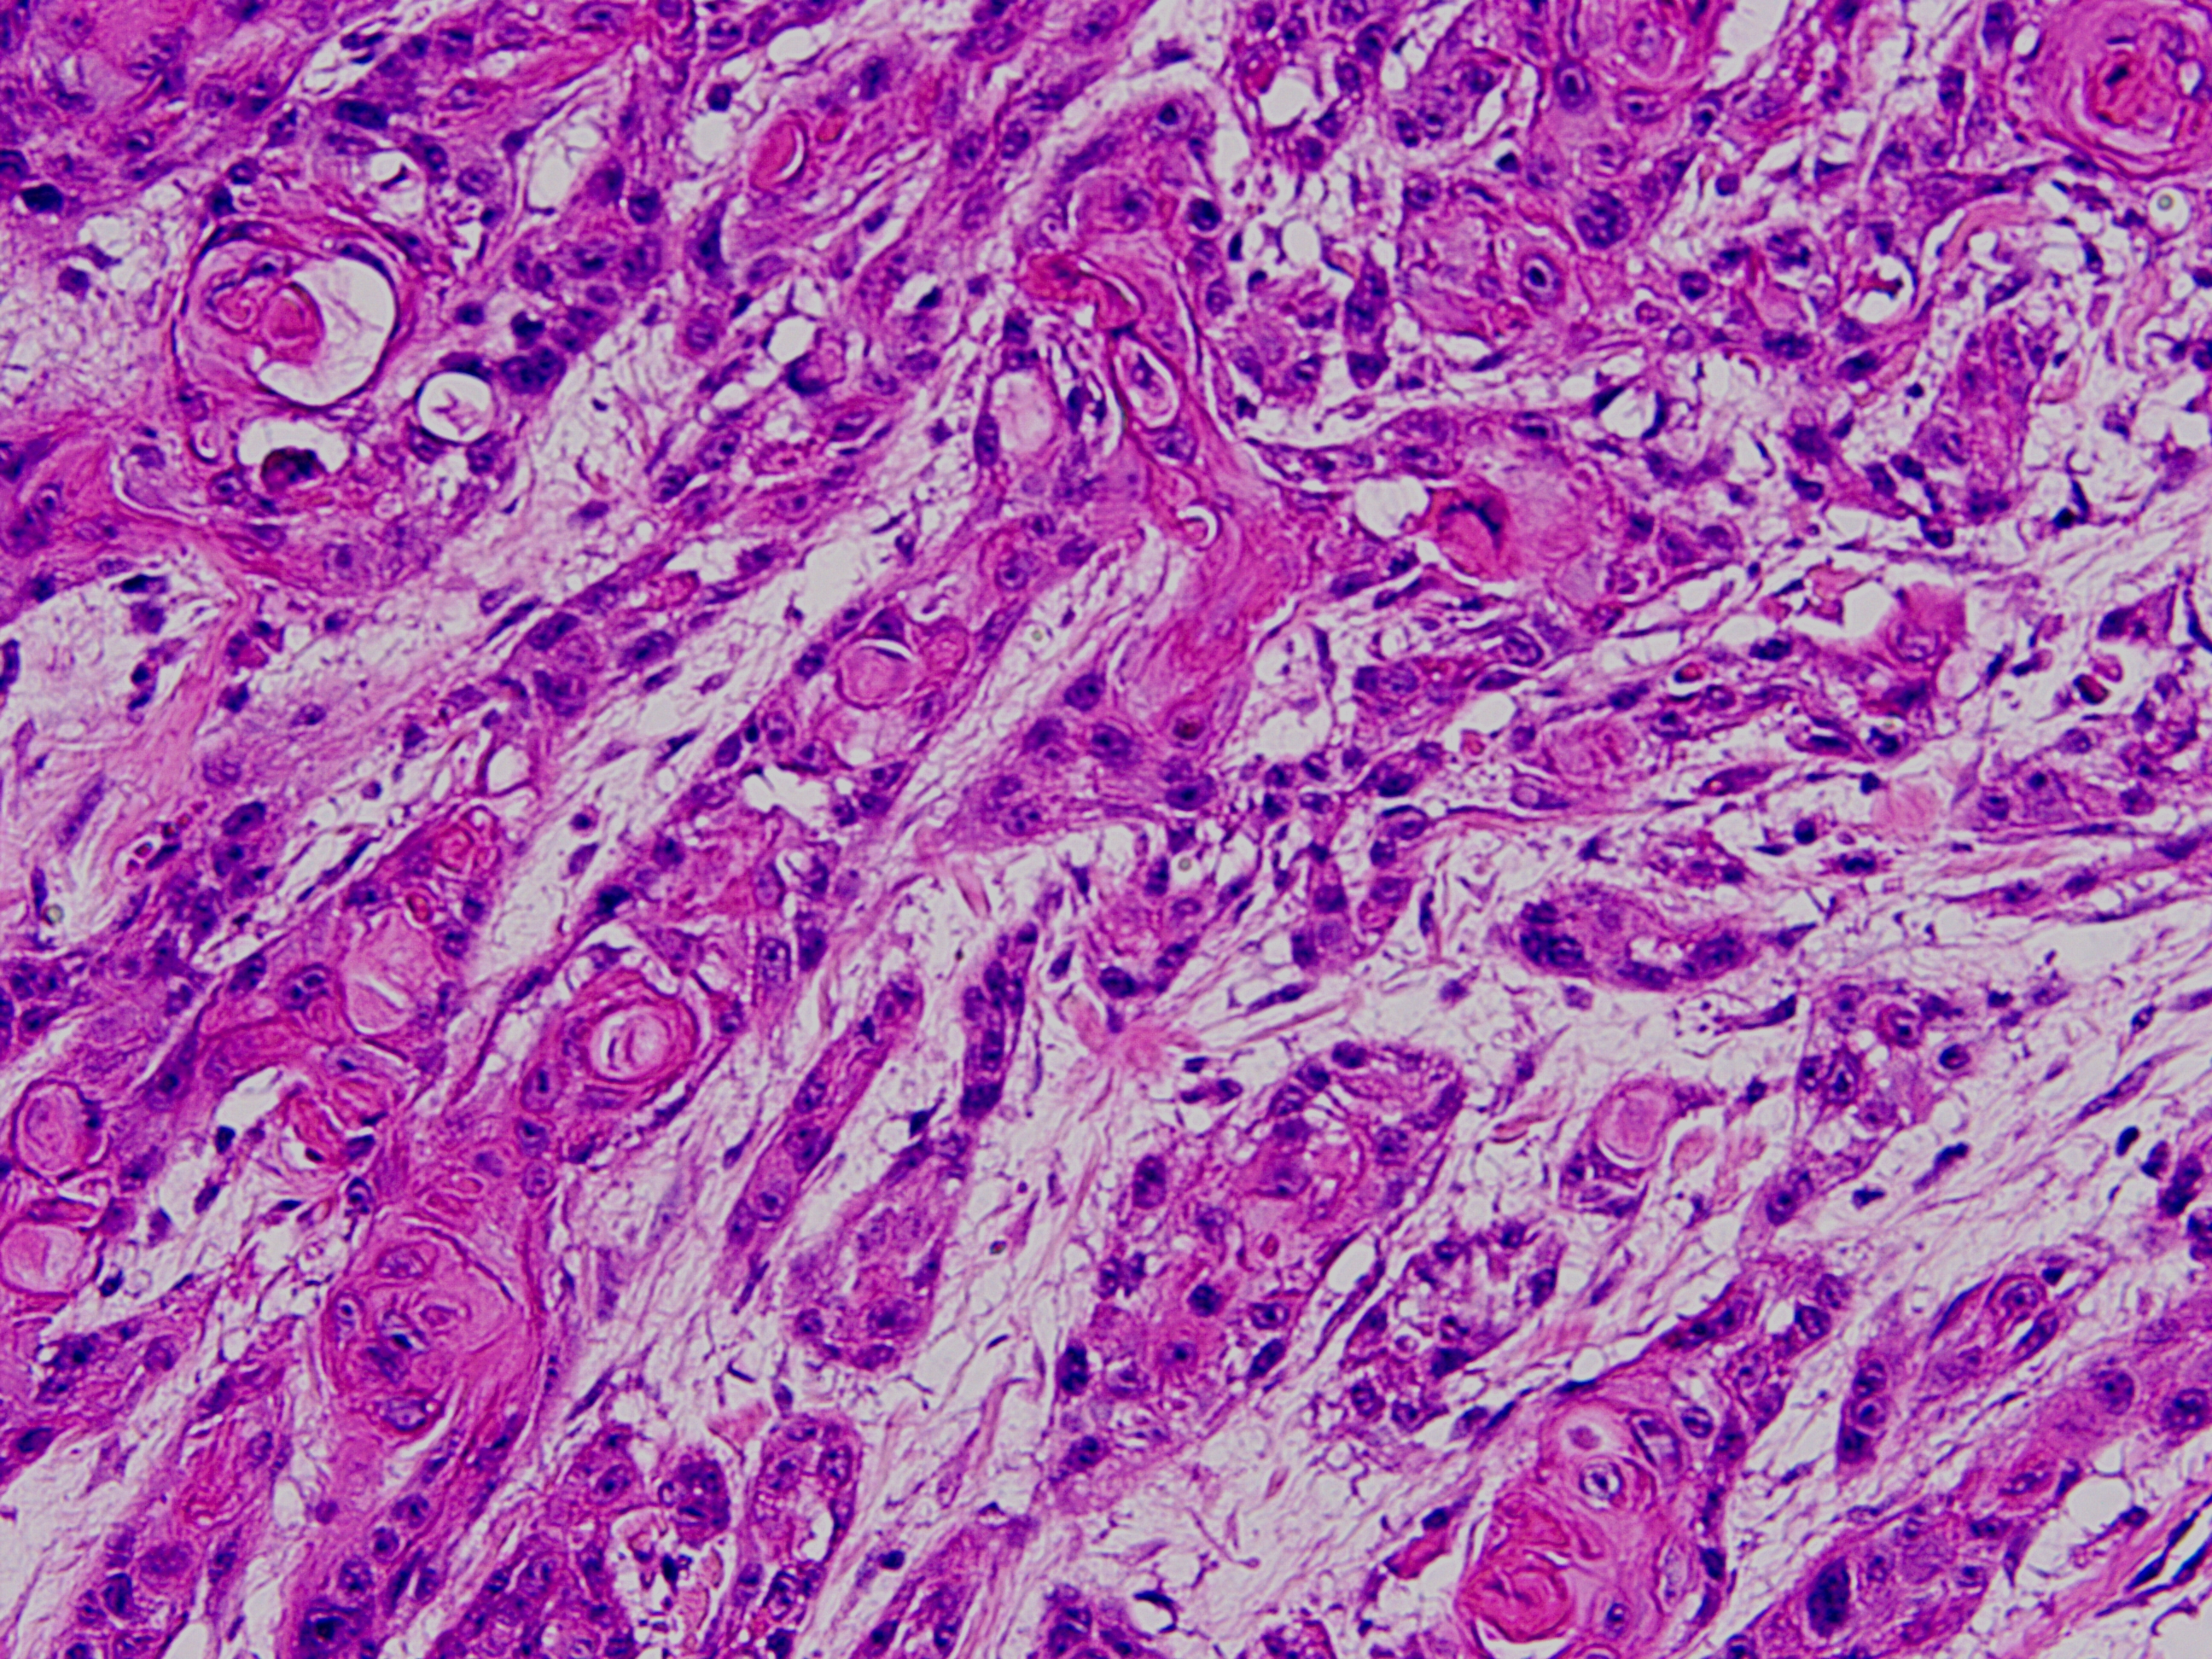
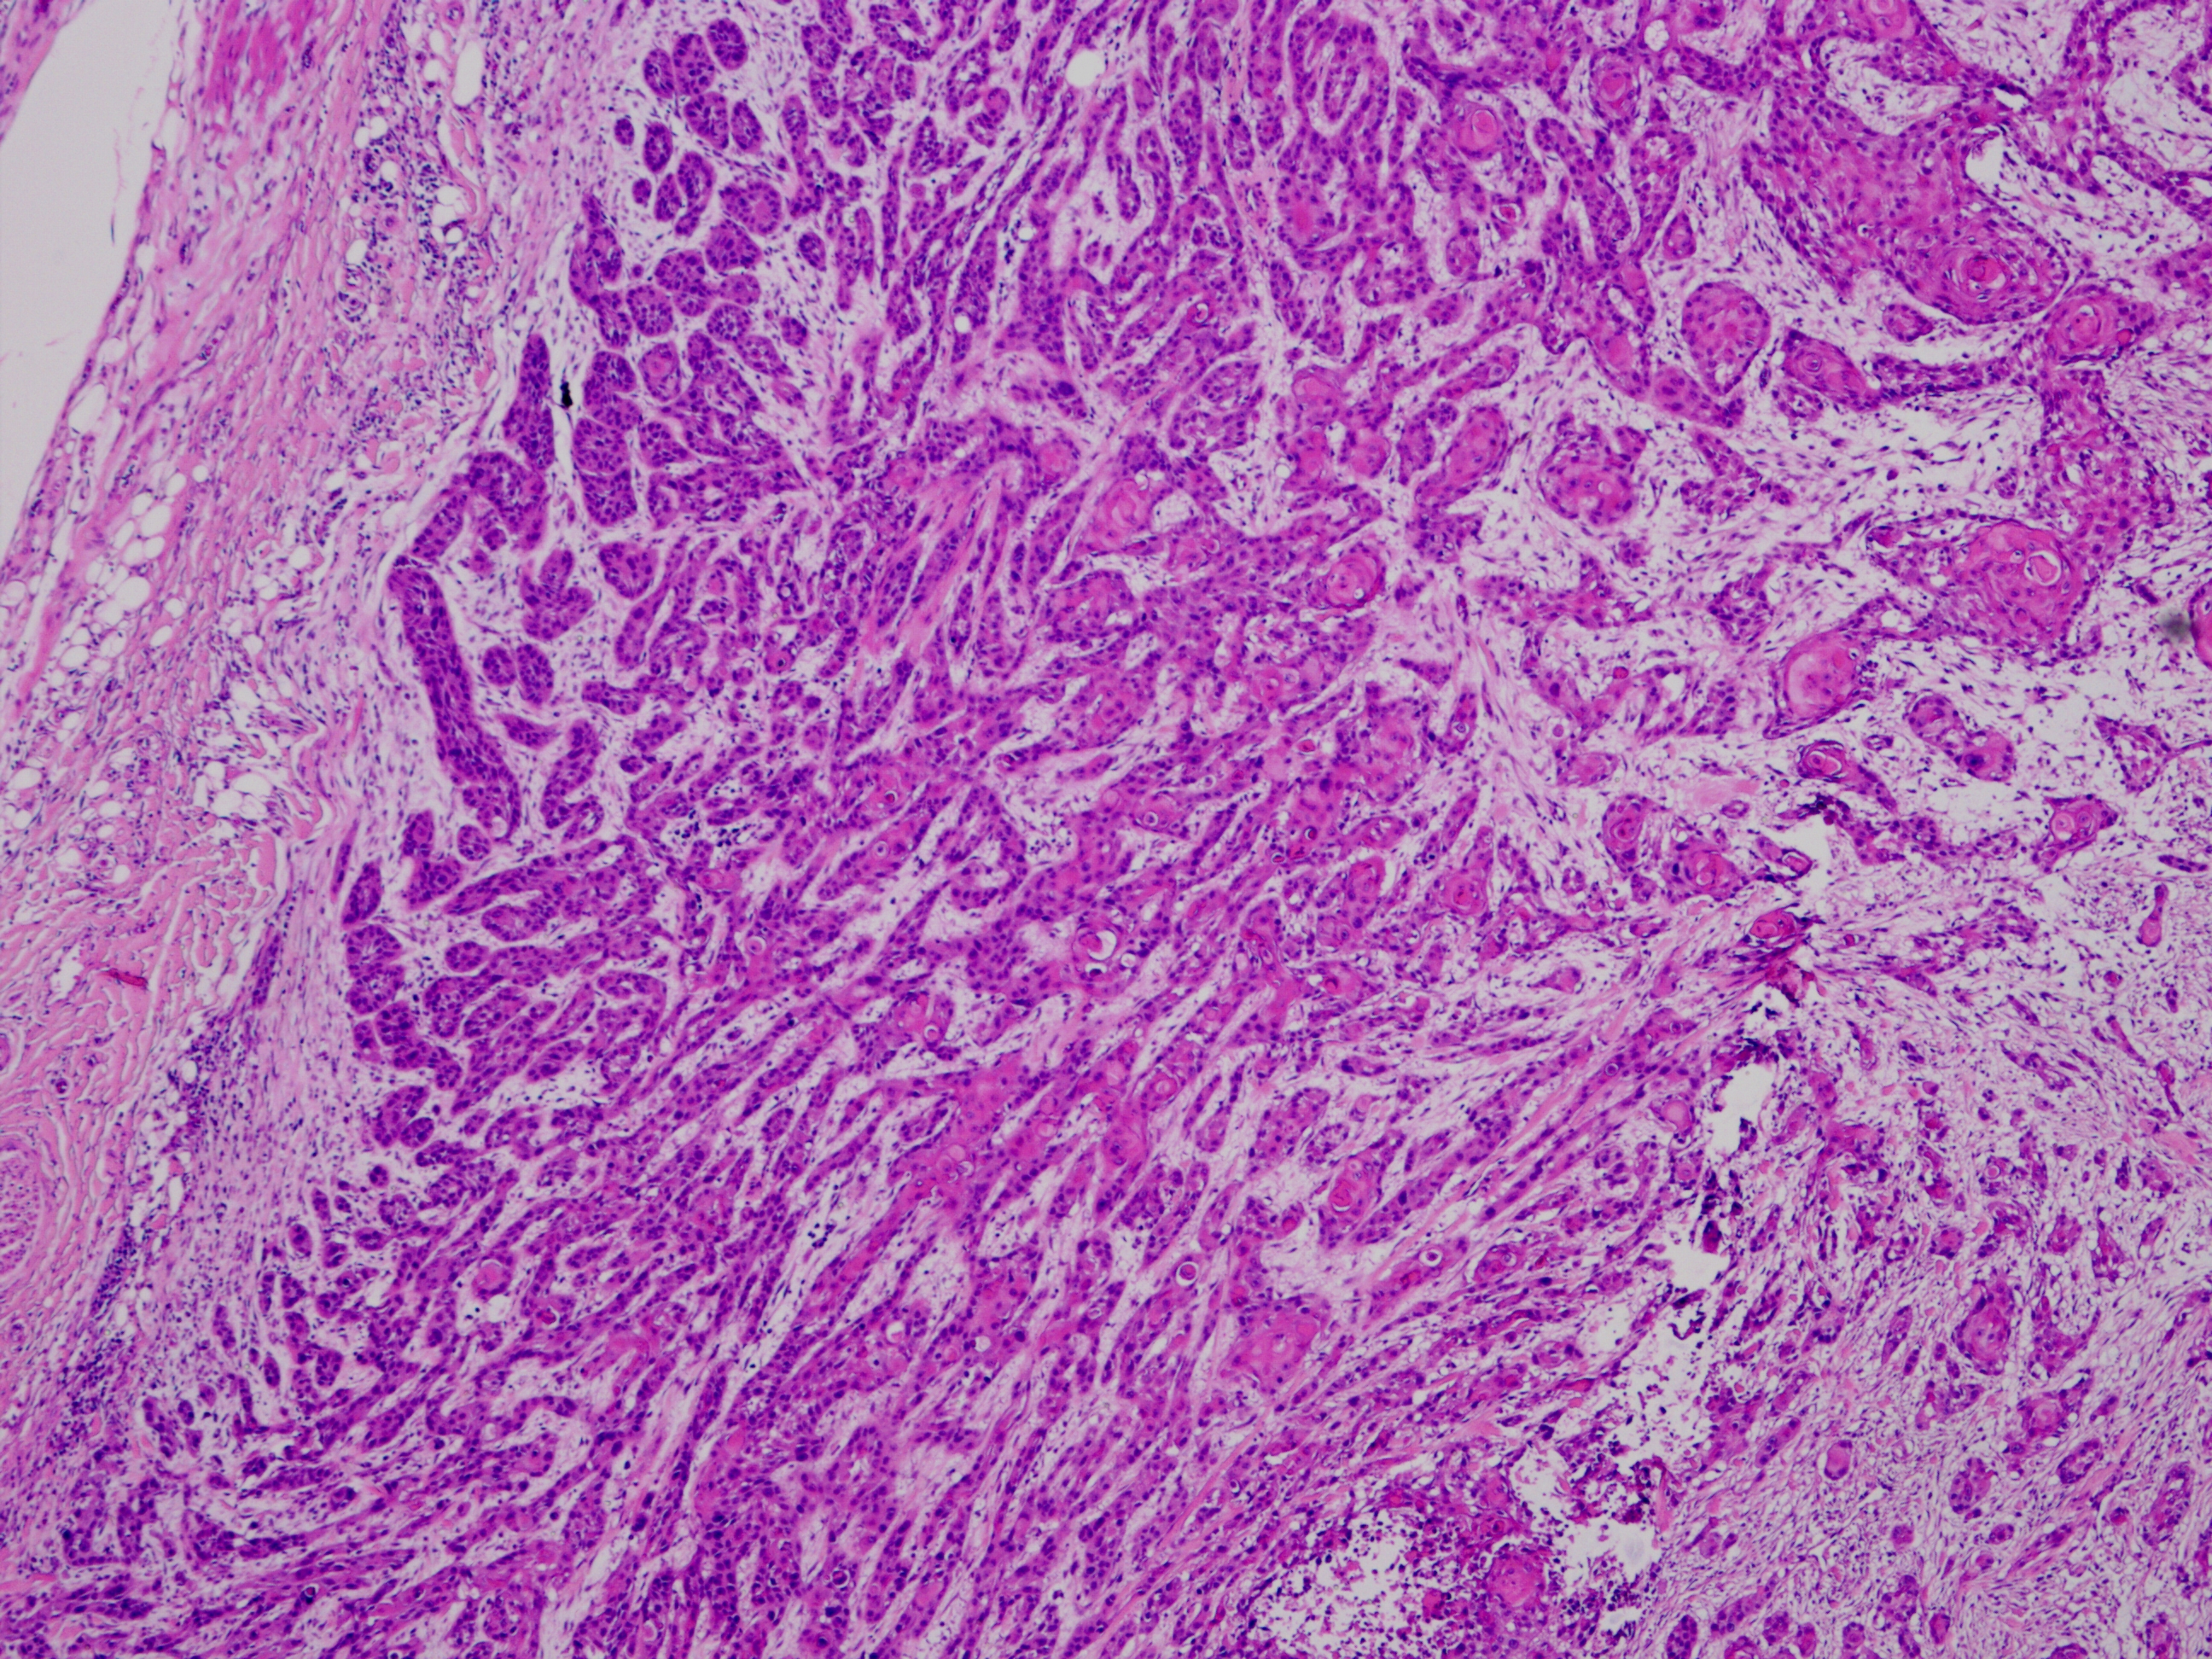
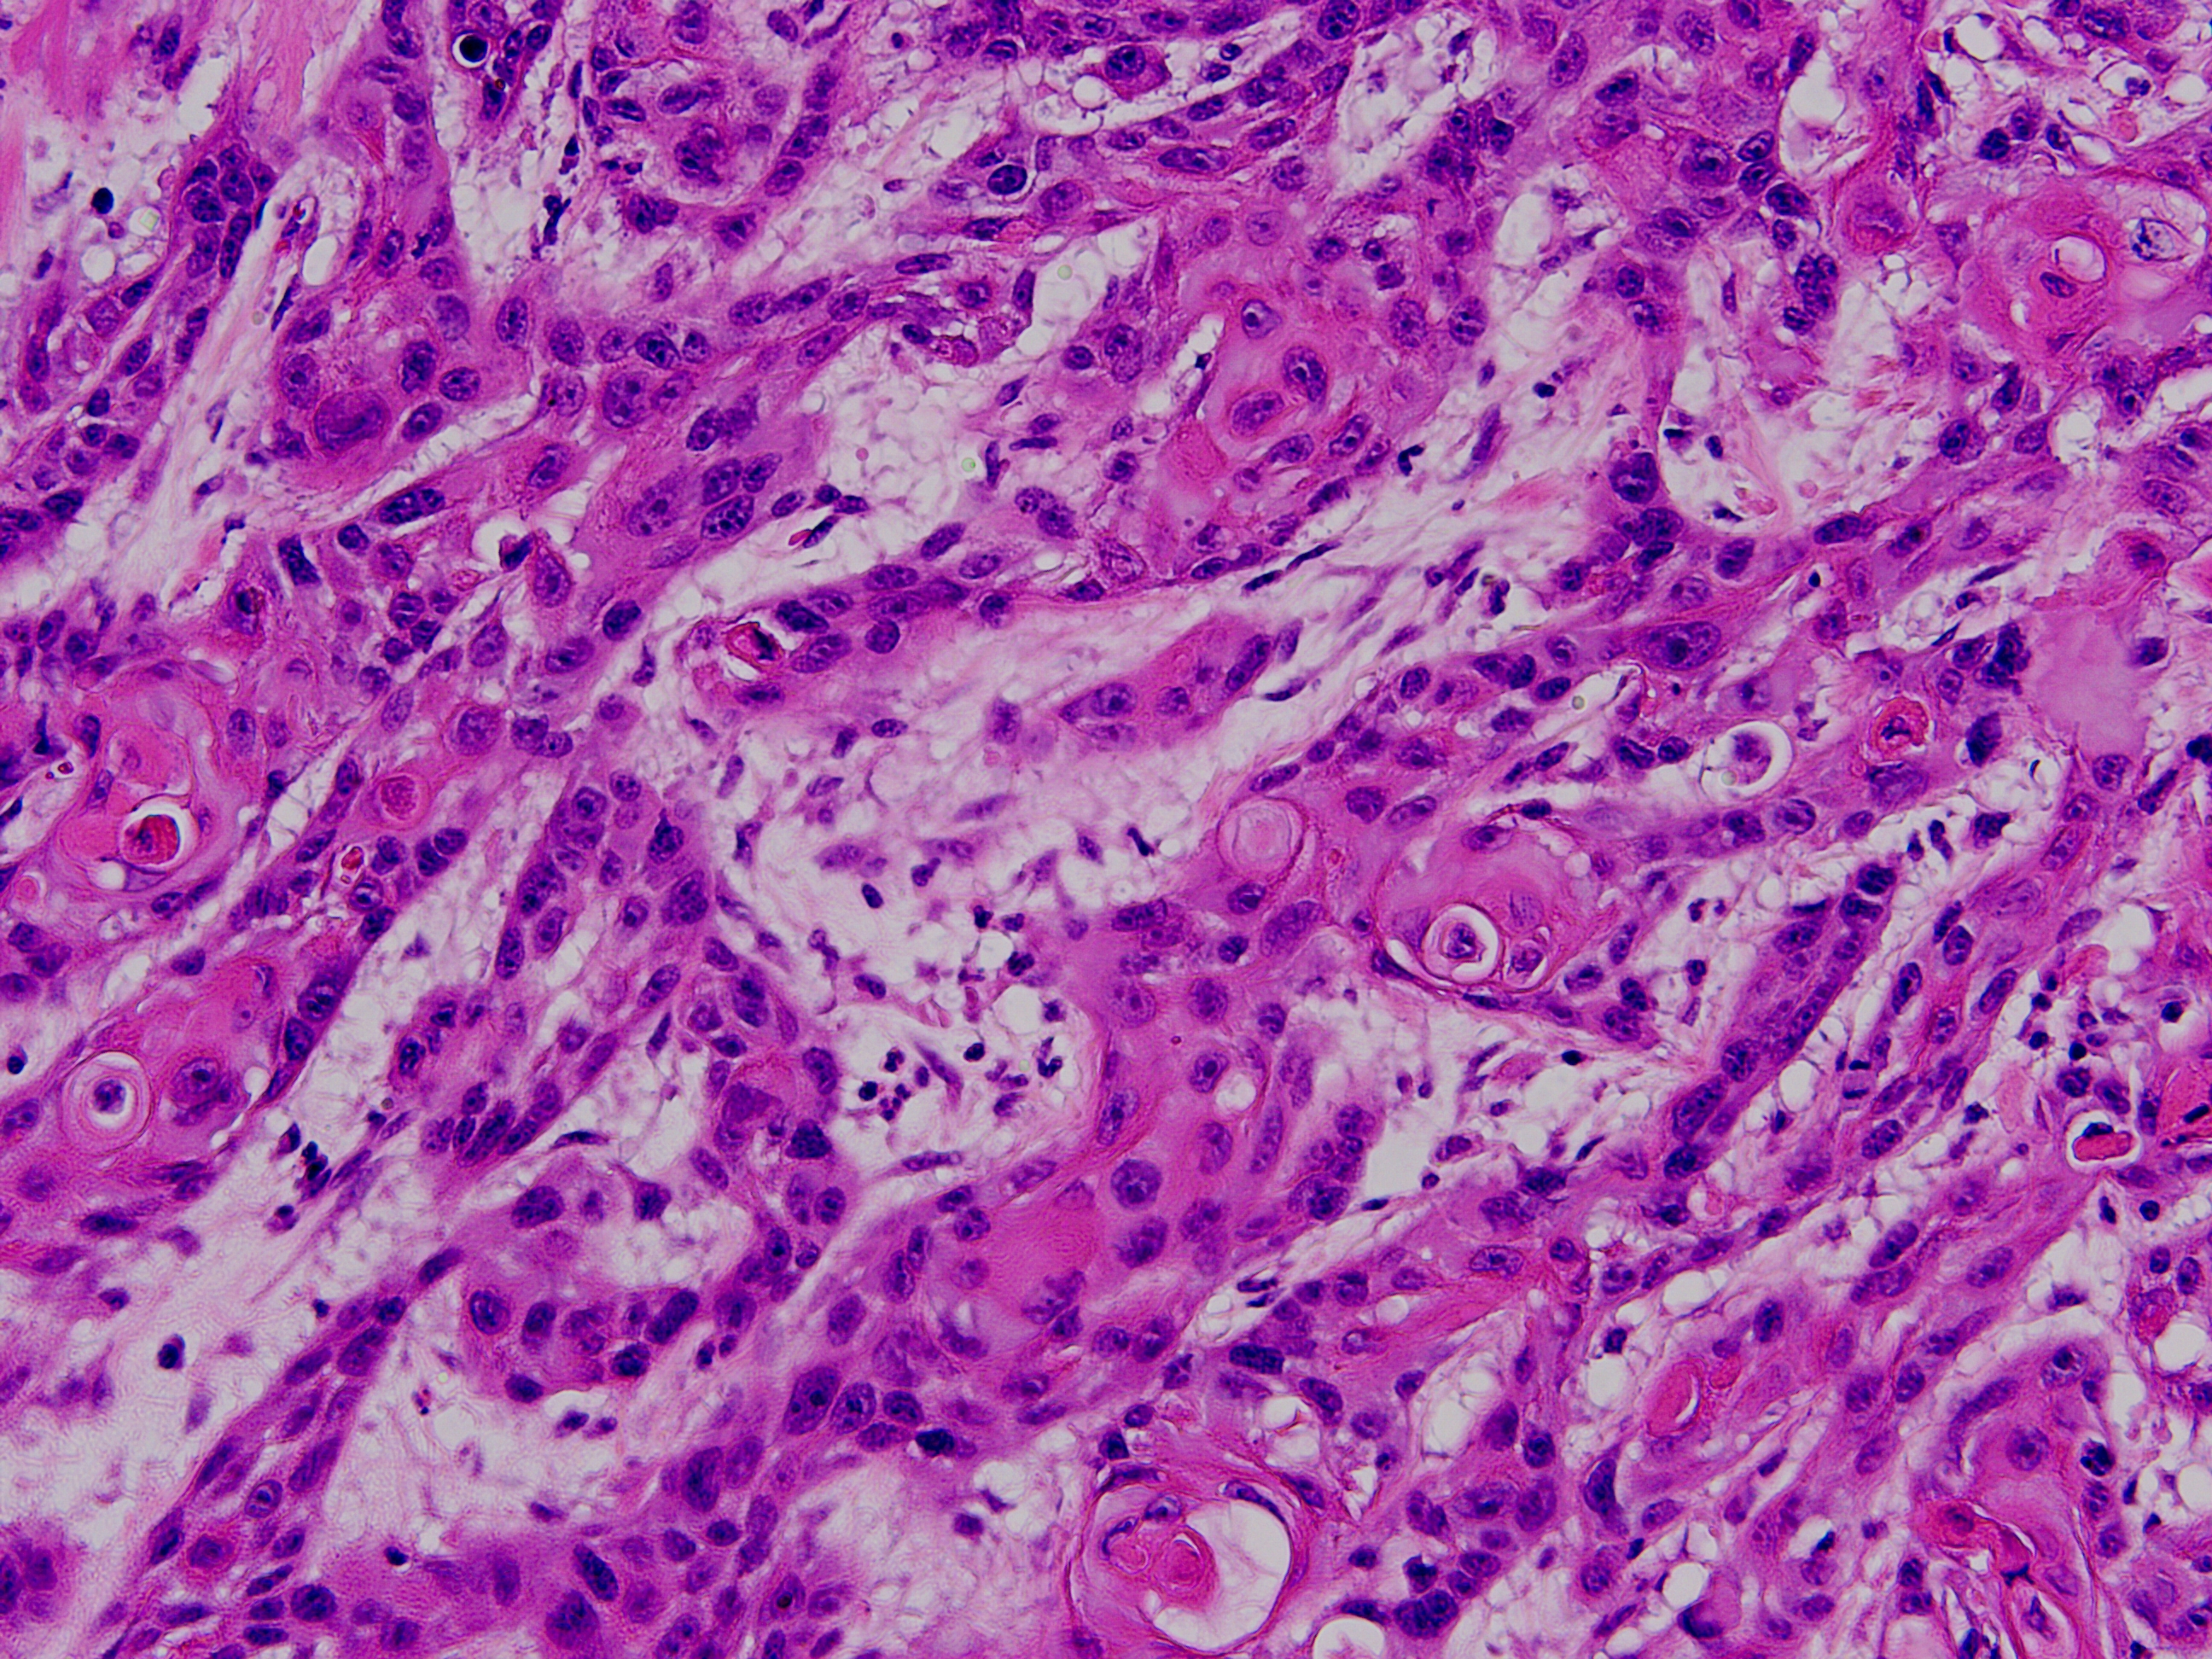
H&E-stained tissue from a patient who had surgery for a lesion of the gingiva or jaw. The photos show the tumor core.
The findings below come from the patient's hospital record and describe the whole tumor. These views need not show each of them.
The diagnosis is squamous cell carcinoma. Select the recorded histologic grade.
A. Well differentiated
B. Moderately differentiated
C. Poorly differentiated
Answer: B. Moderately differentiated.
The patient's record lists regional lymph node metastasis. The record does not list perineural invasion or vascular invasion. The record gives the surgical margin as clear of tumor.